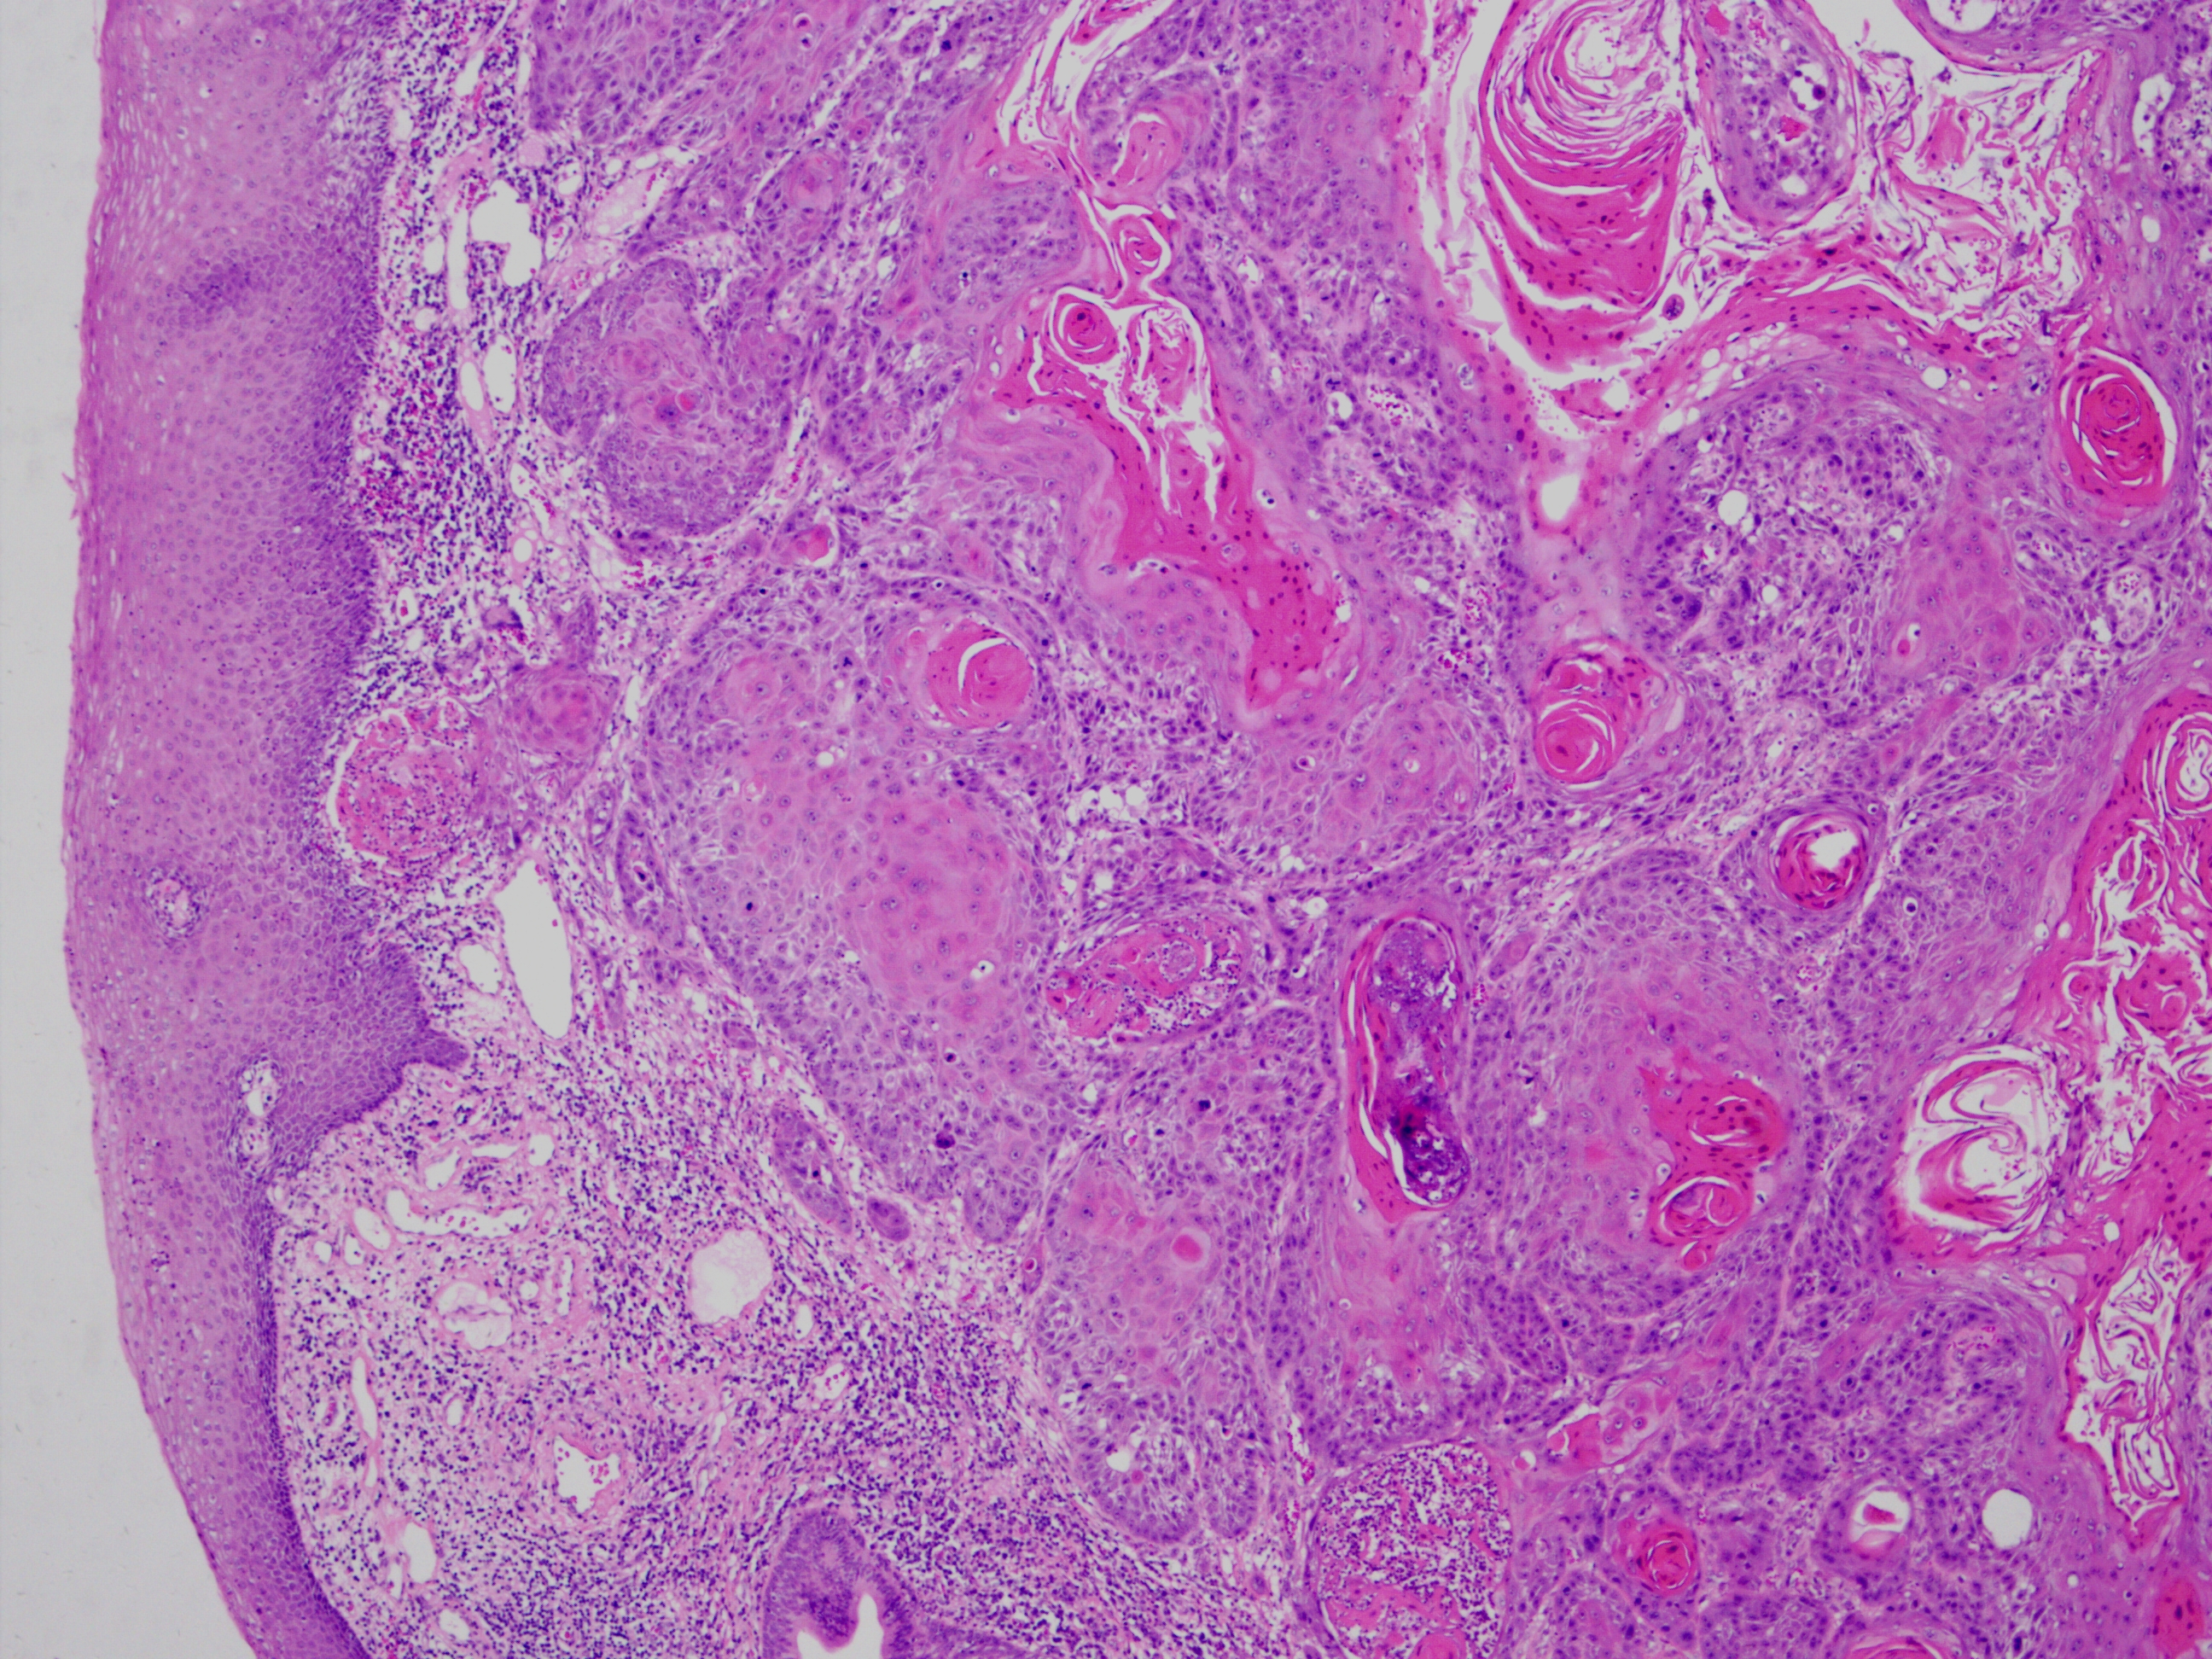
(H&E, 4x objective)
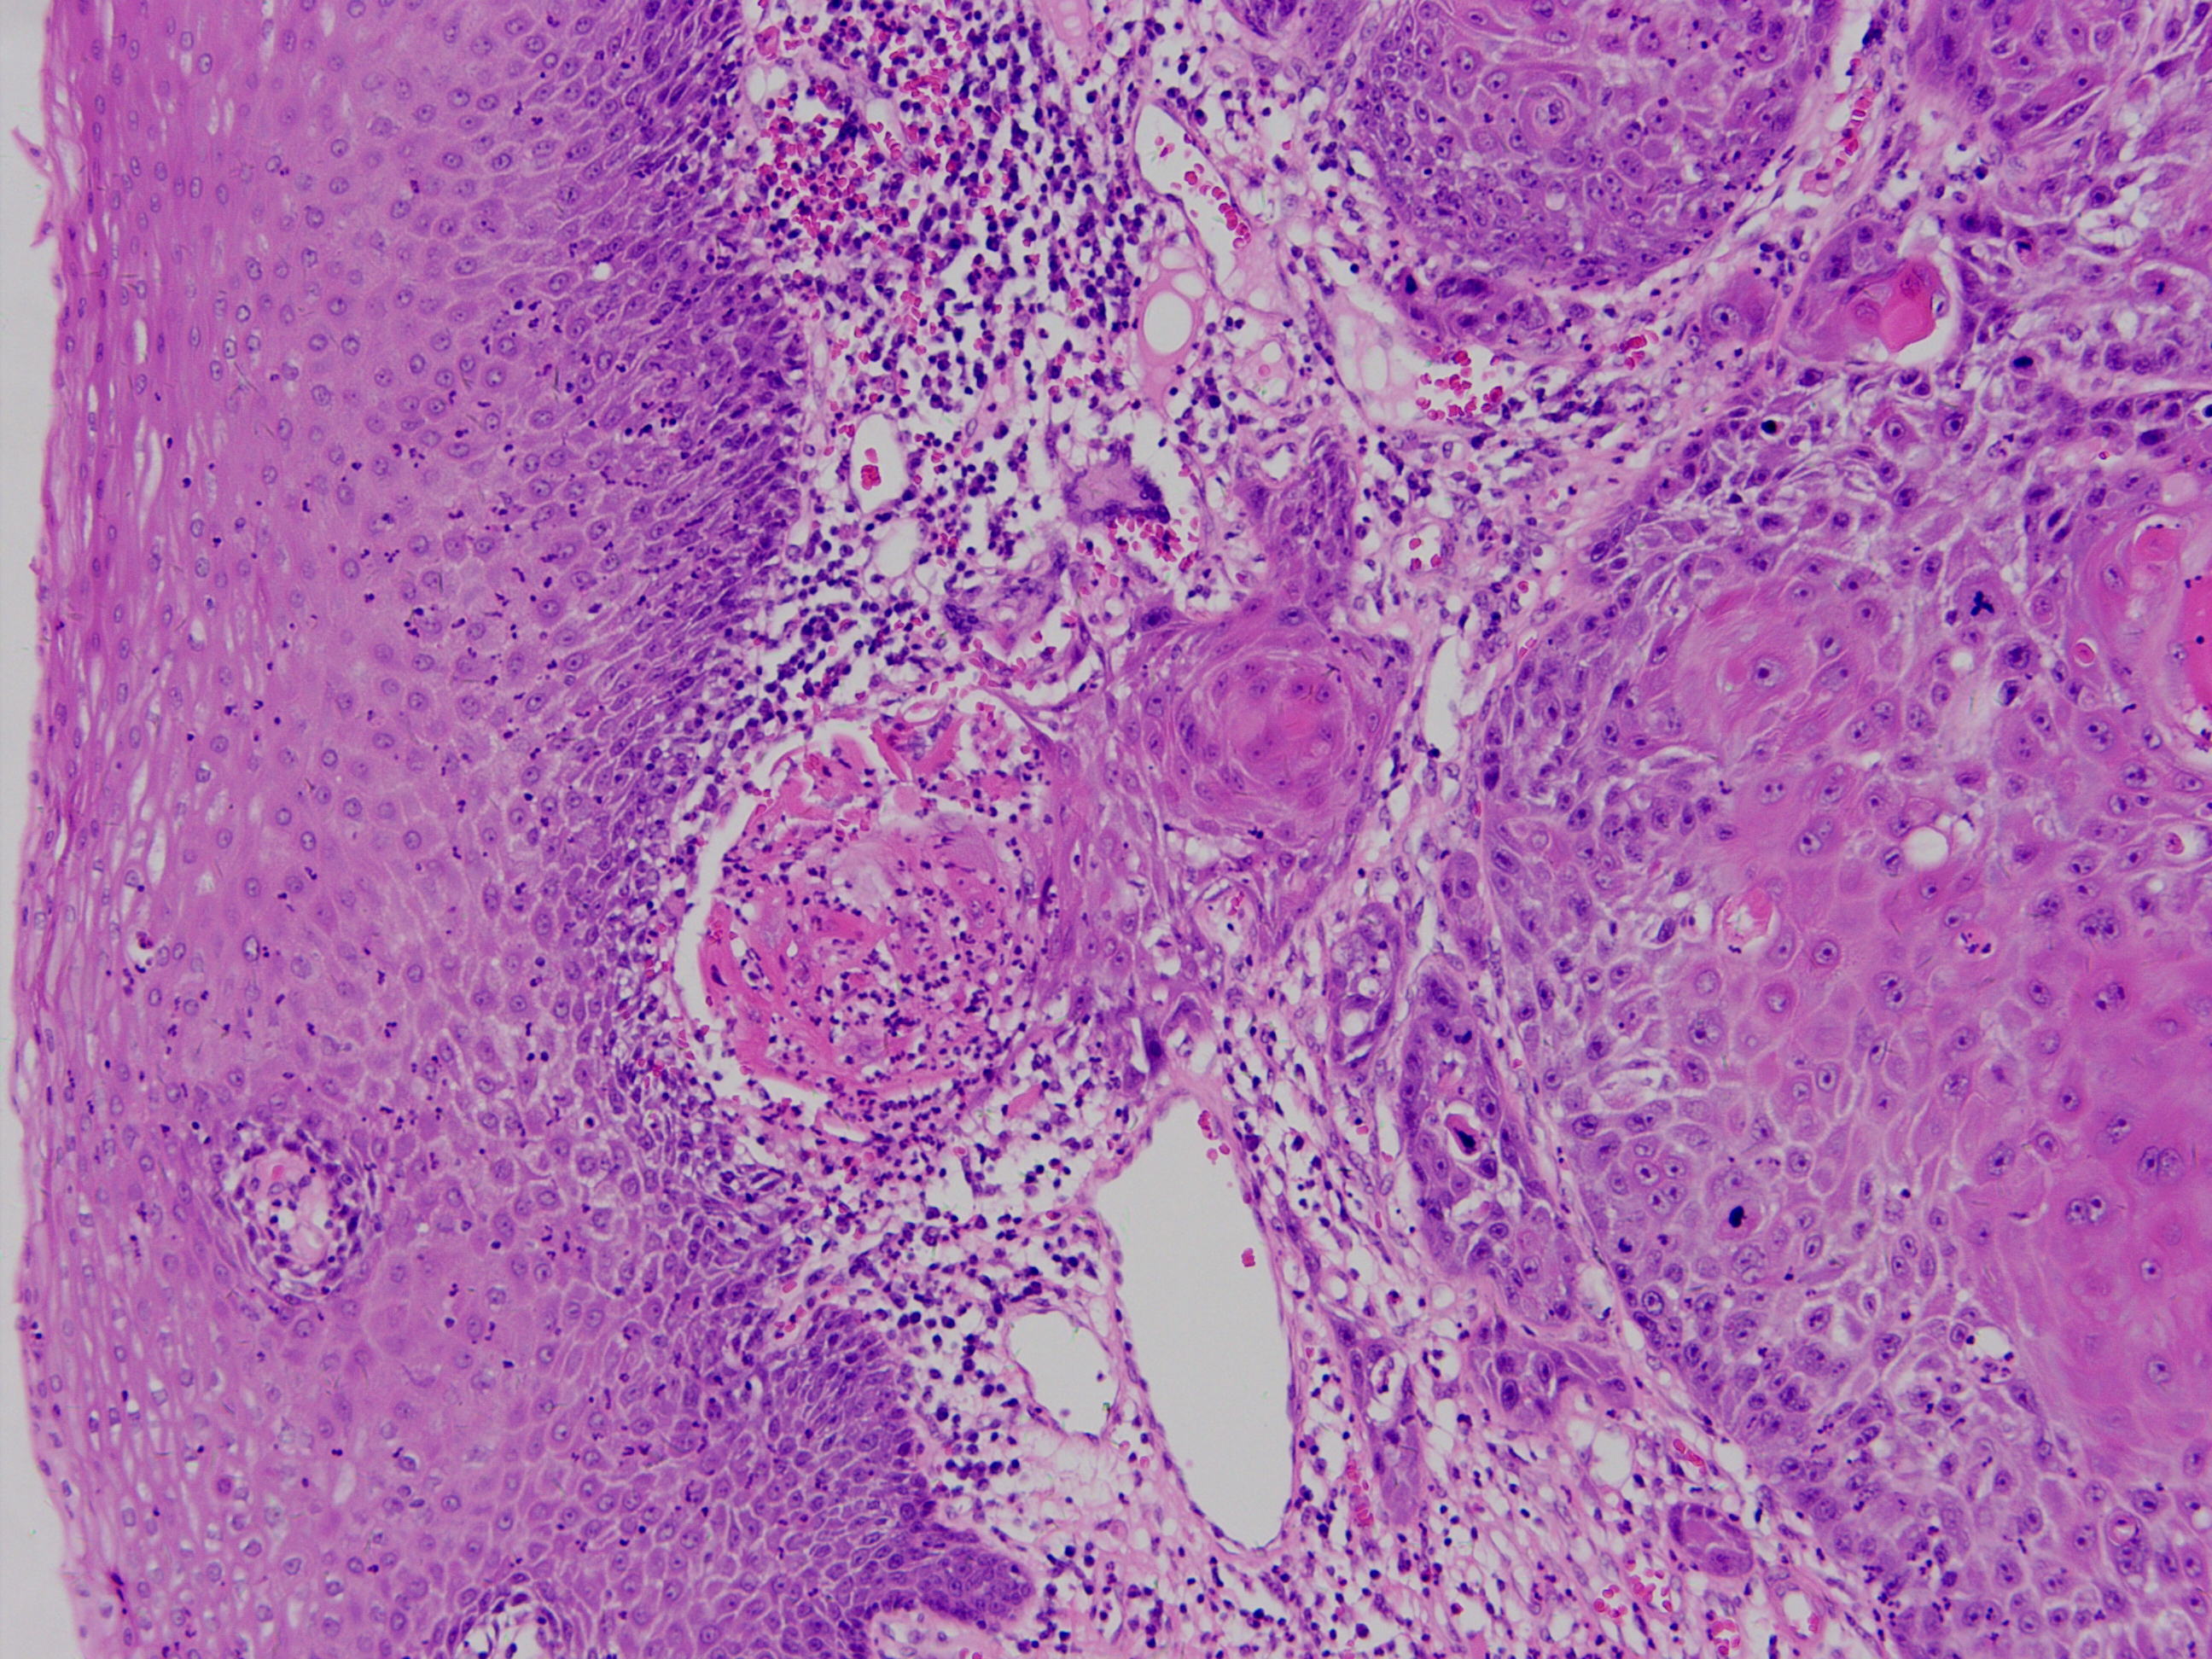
(H&E, 10x objective)
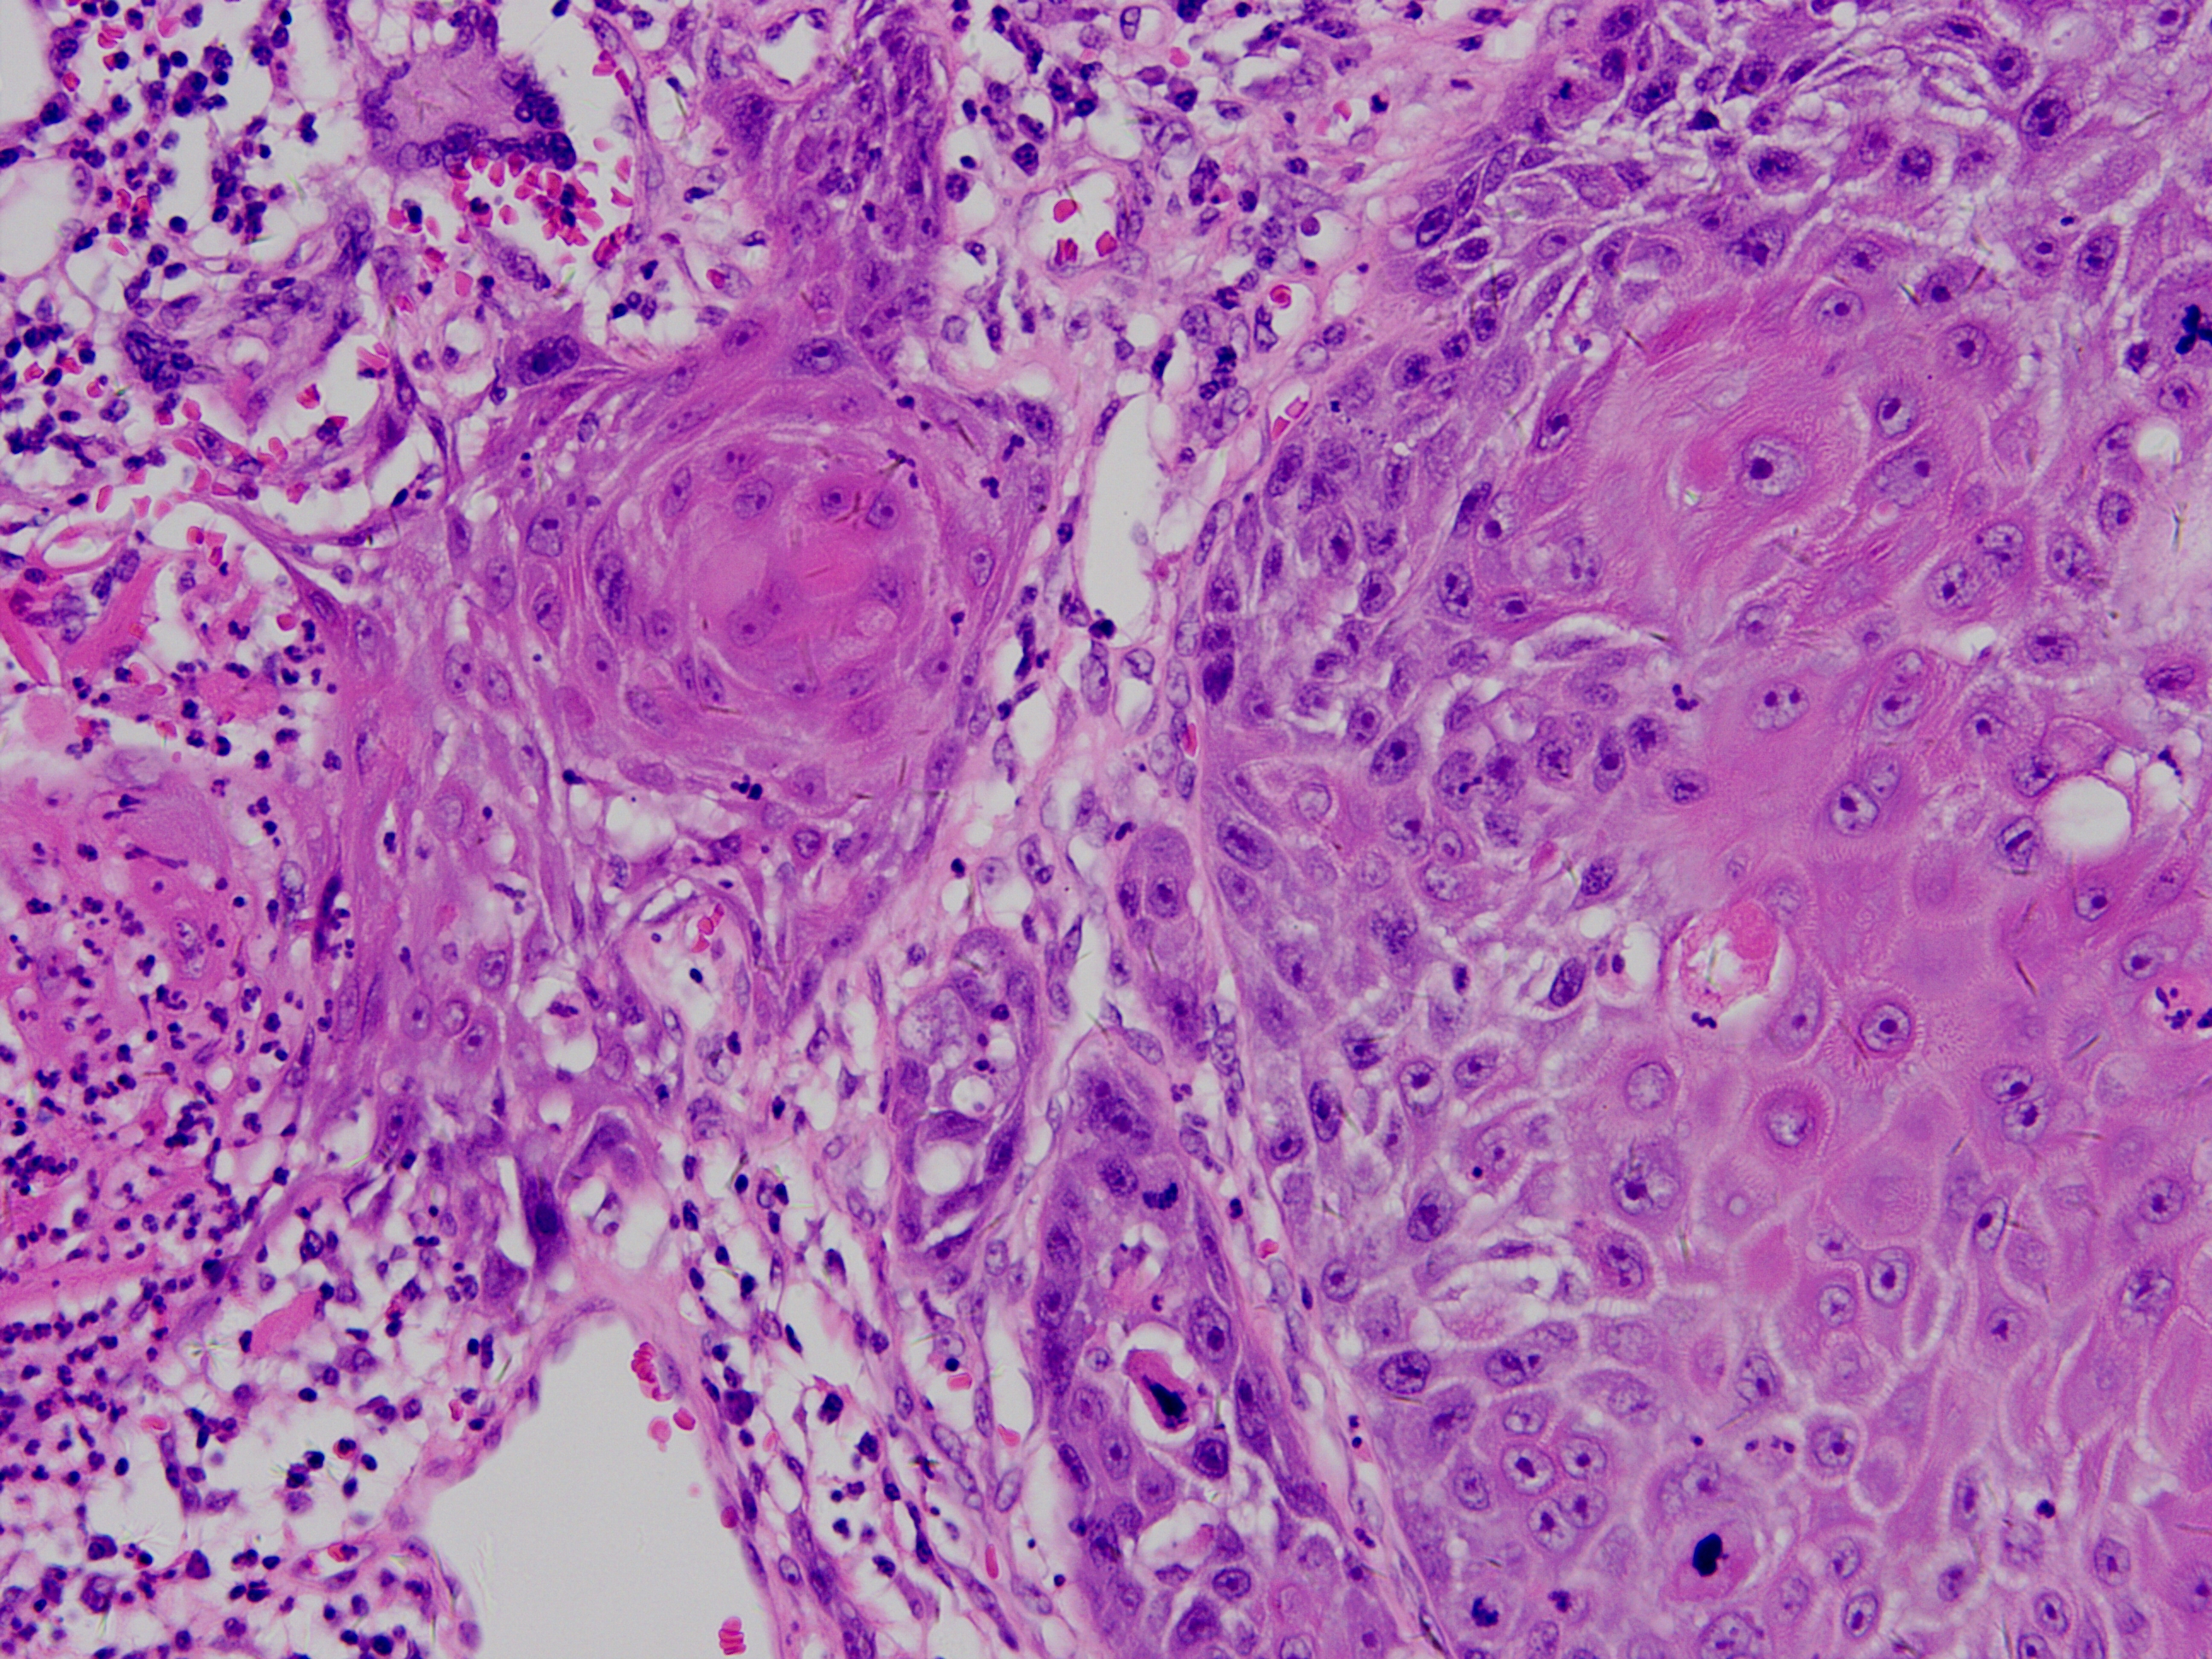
(H&E, 20x objective)
Histology of a lesion of the tongue (H&E). The pathologist photographed the lesion.
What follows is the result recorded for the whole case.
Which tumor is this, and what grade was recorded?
Squamous cell carcinoma, moderately differentiated.